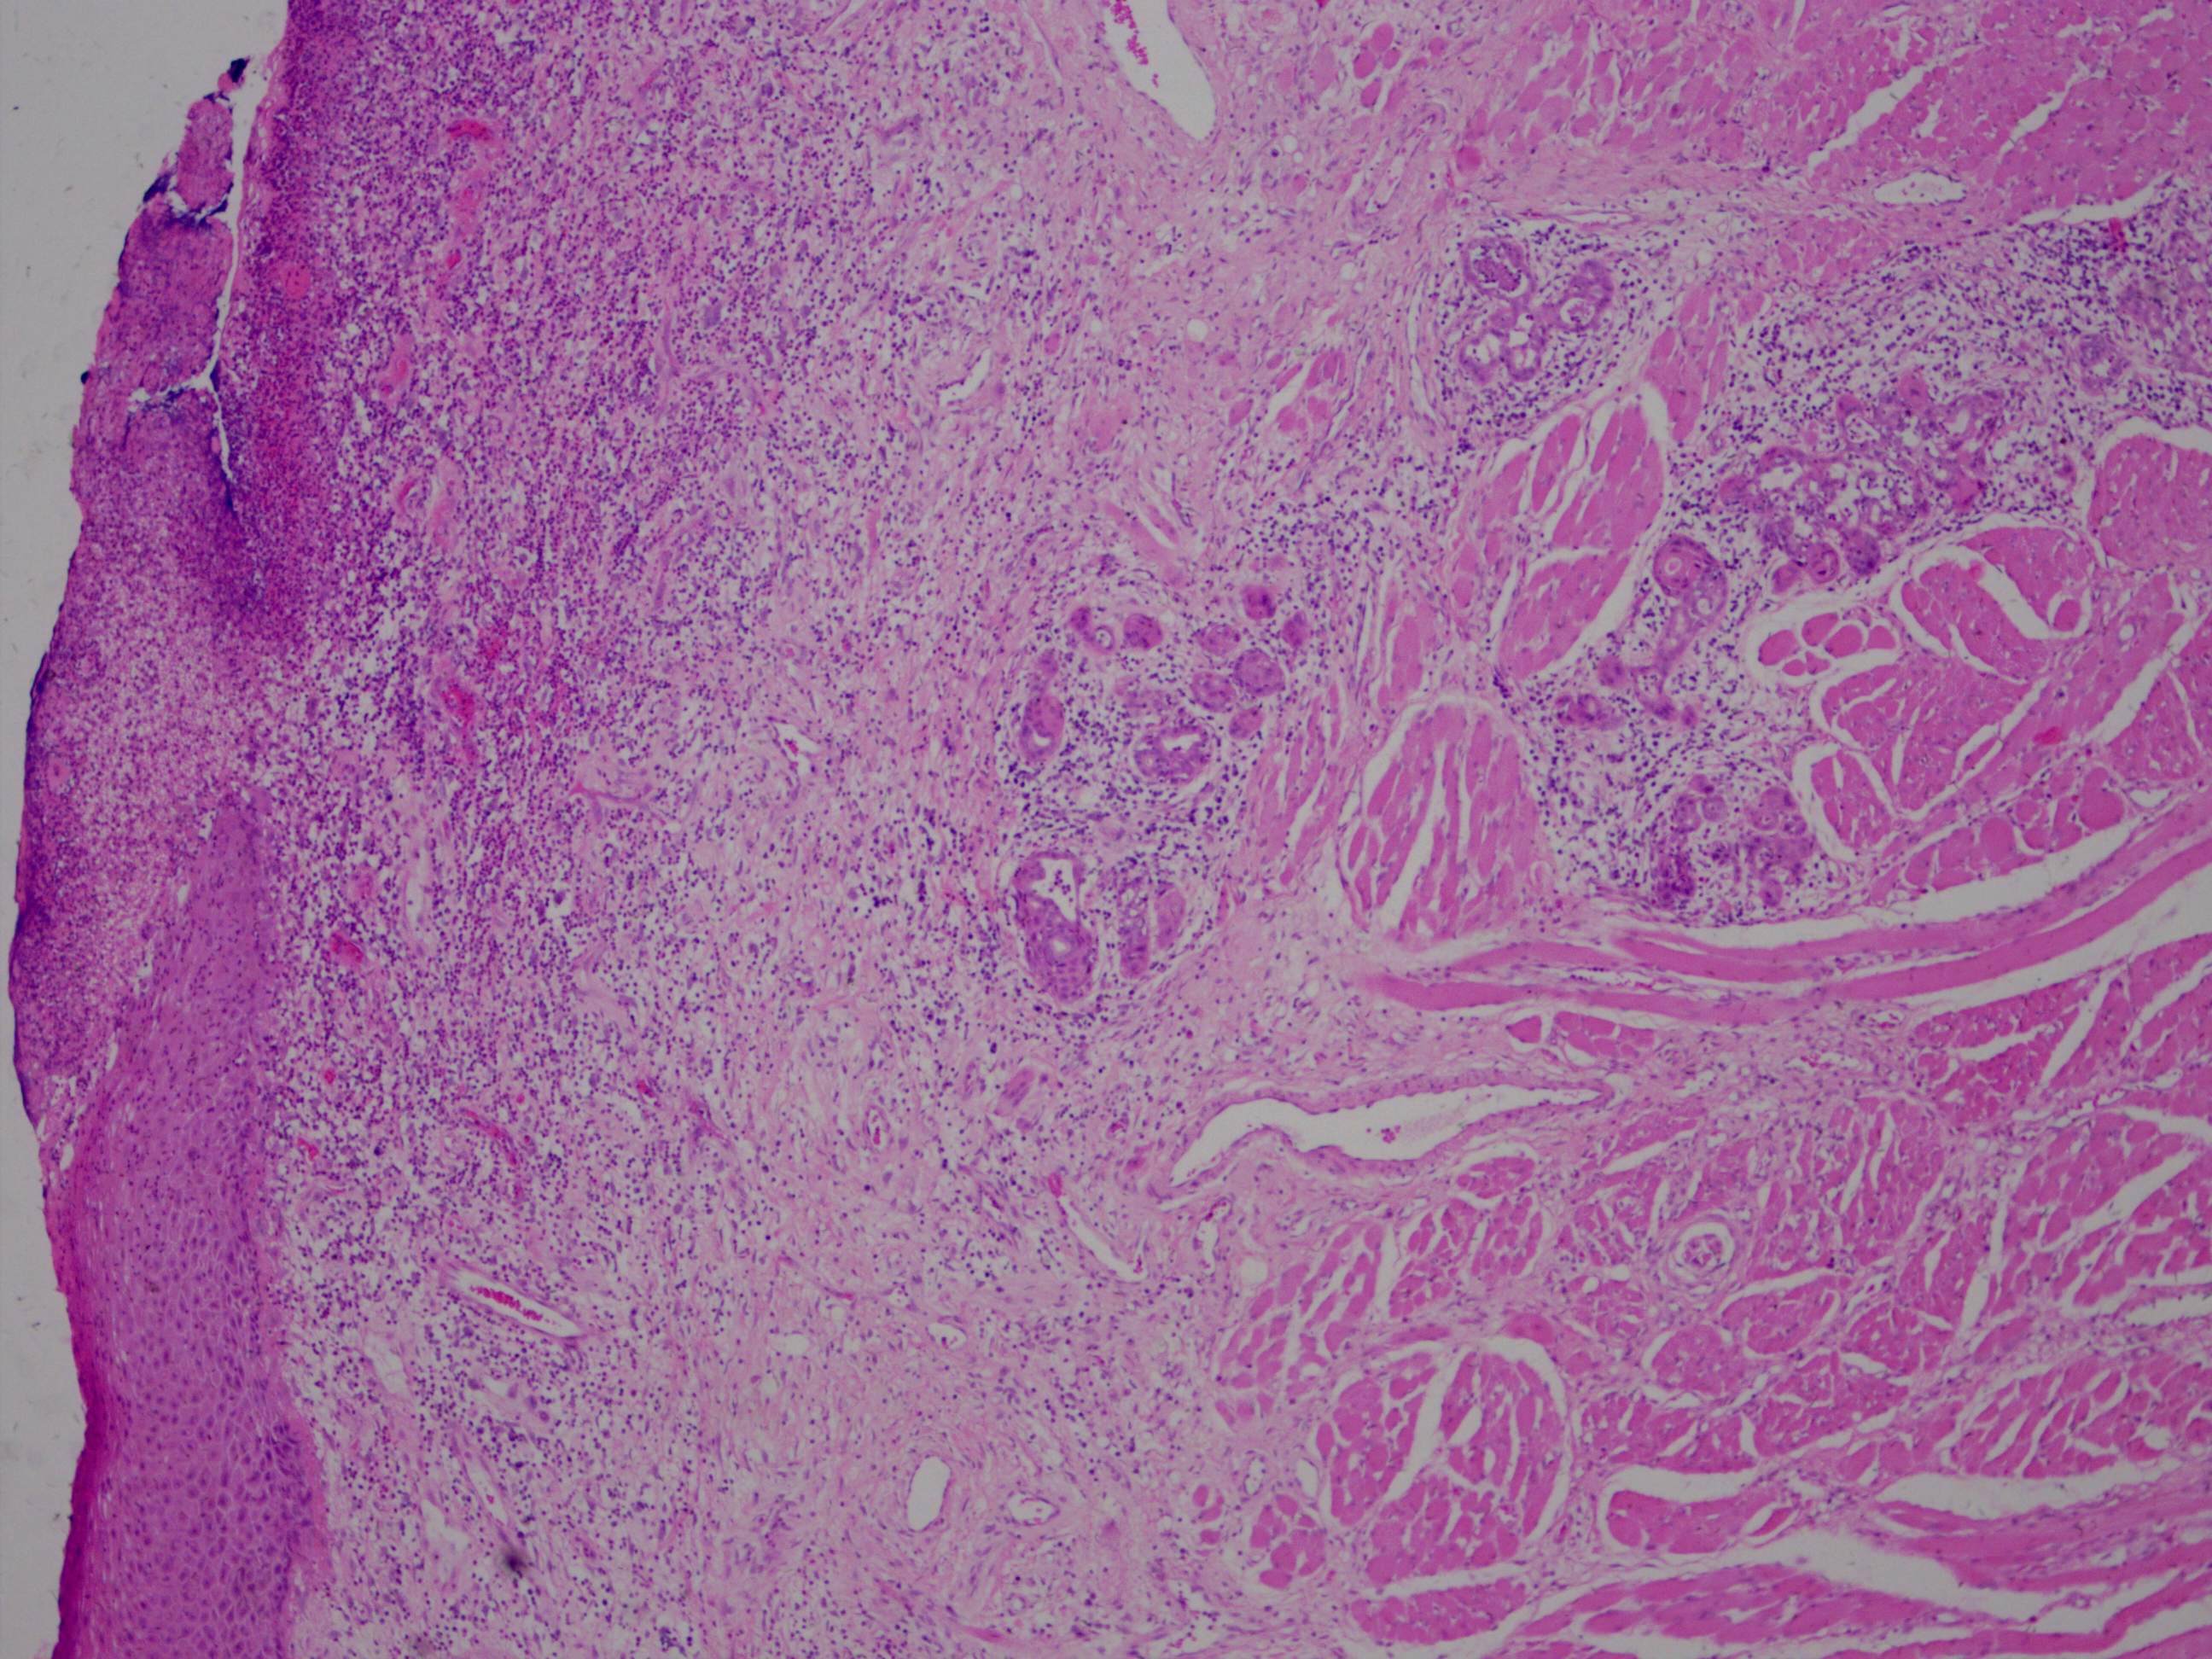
Image 1: H&E stain, total magnification 40×.
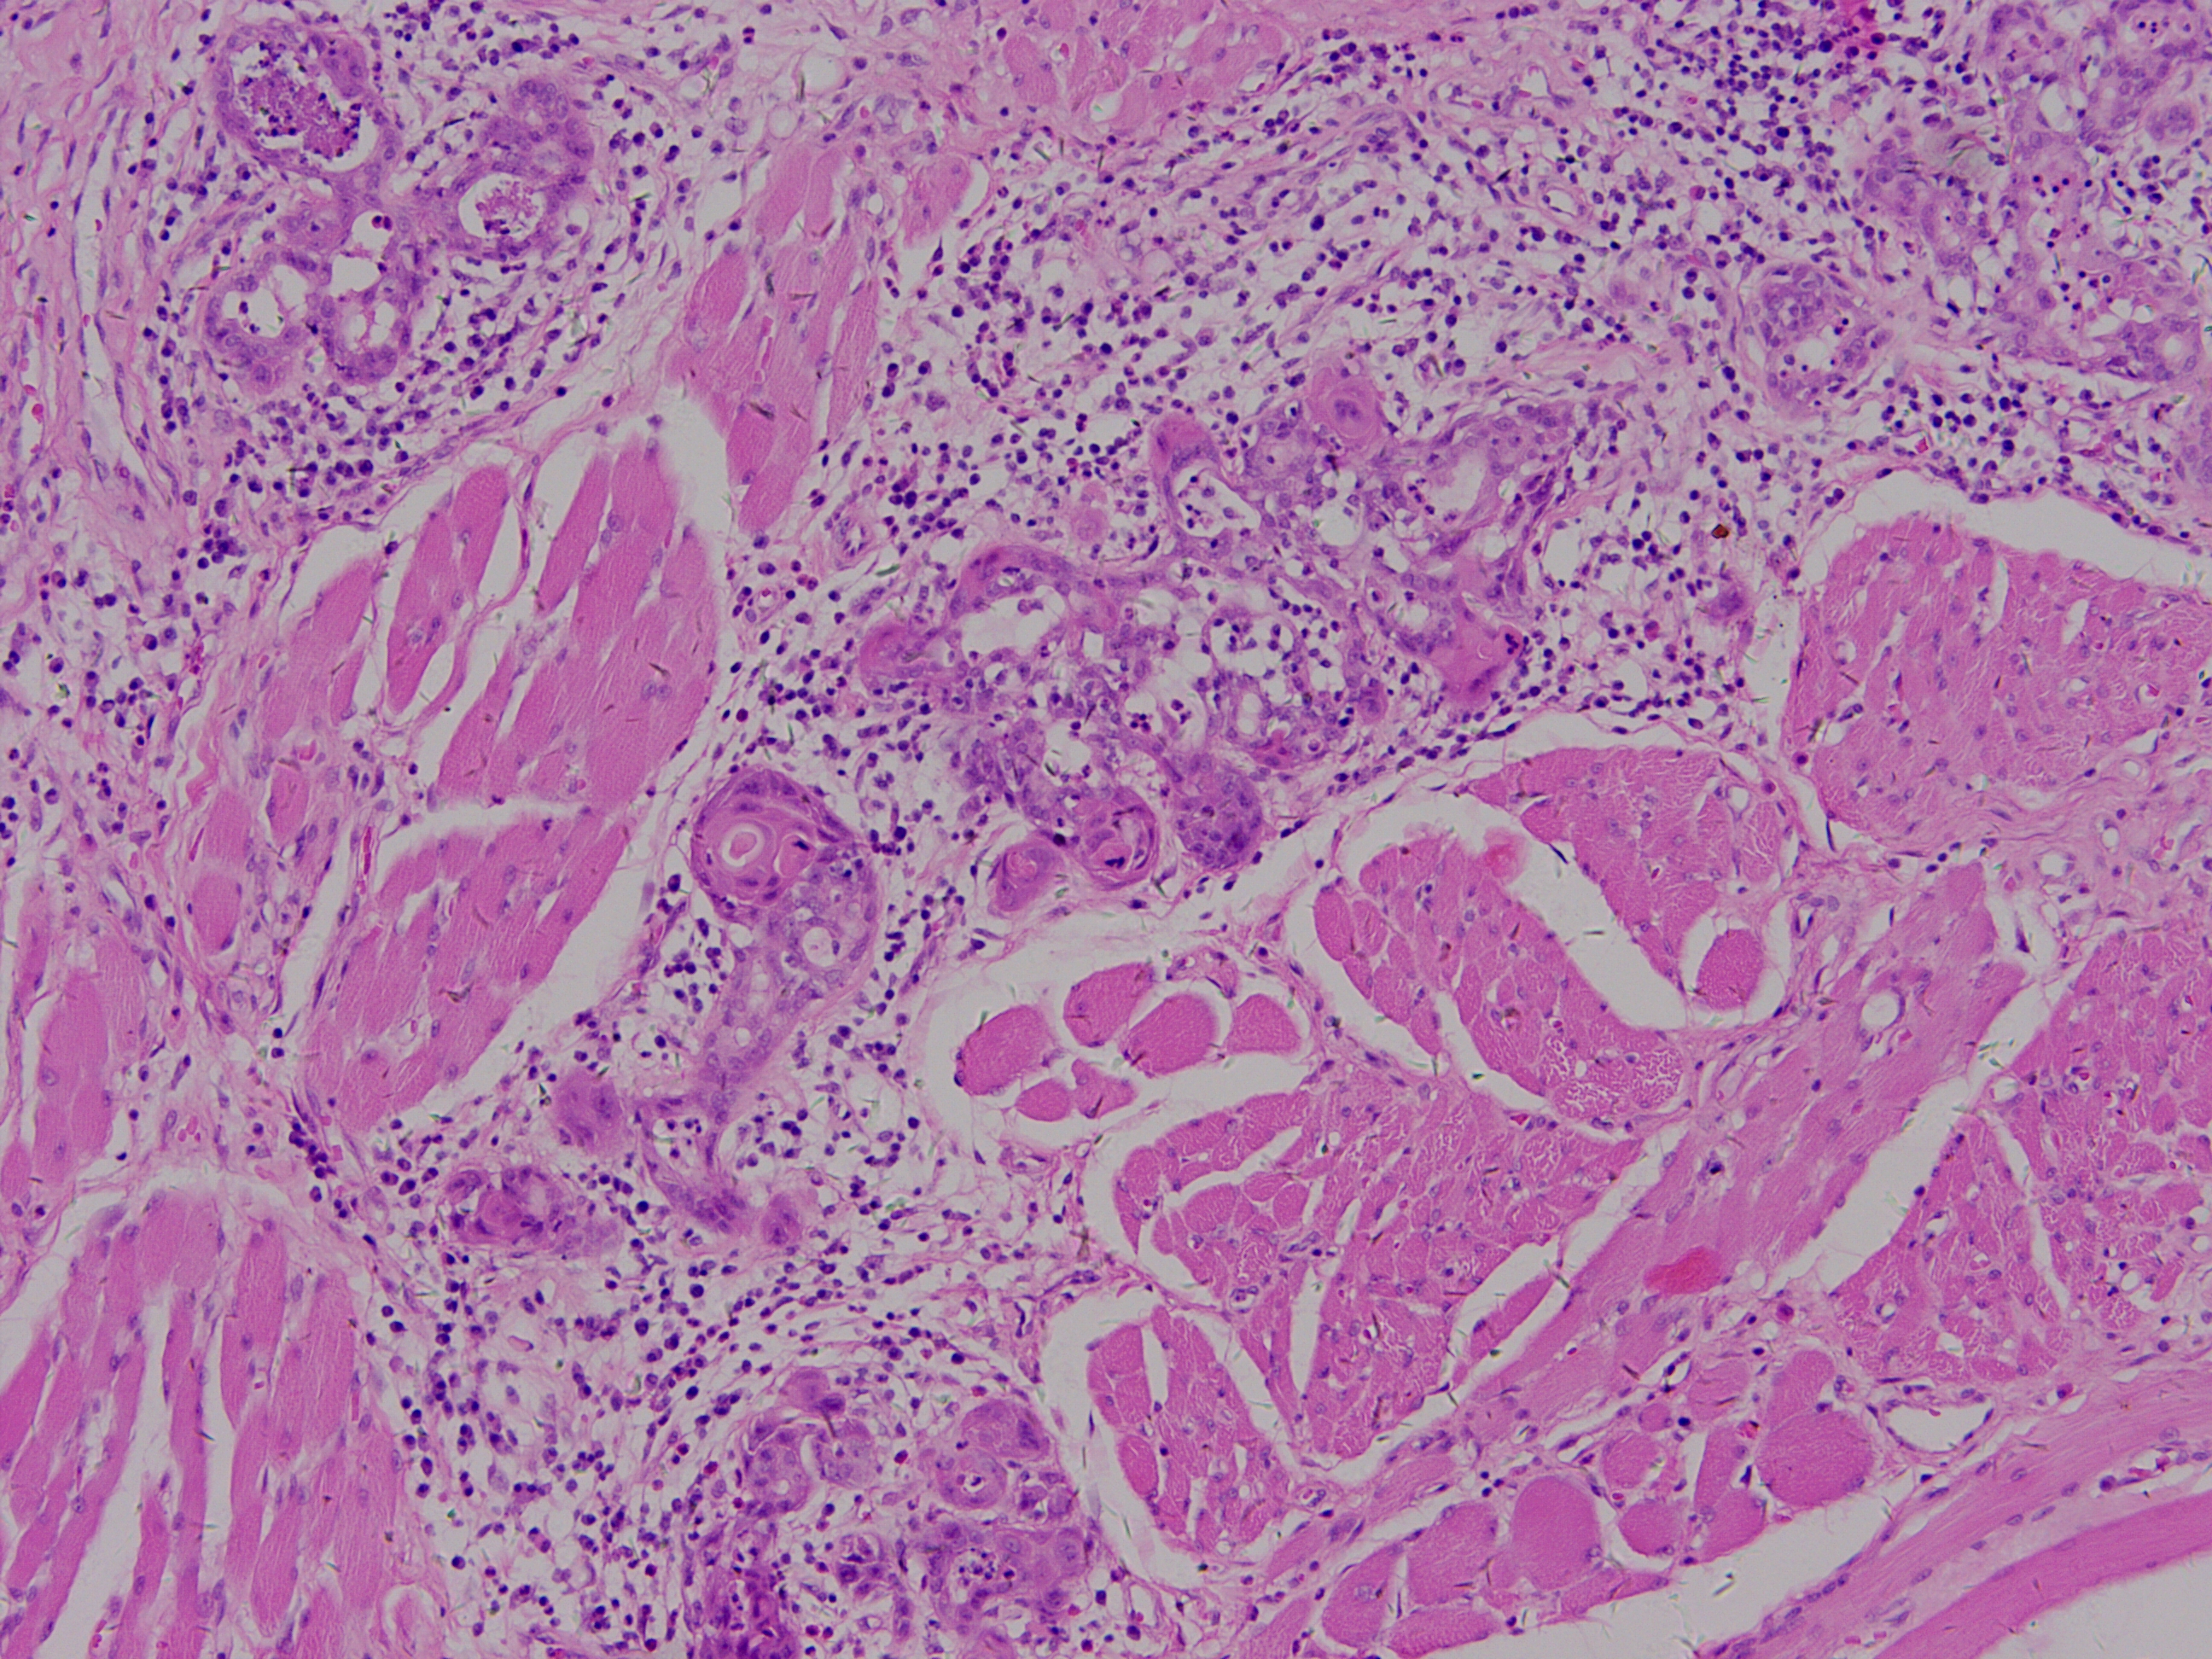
Image 2: H&E stain, total magnification 100×.
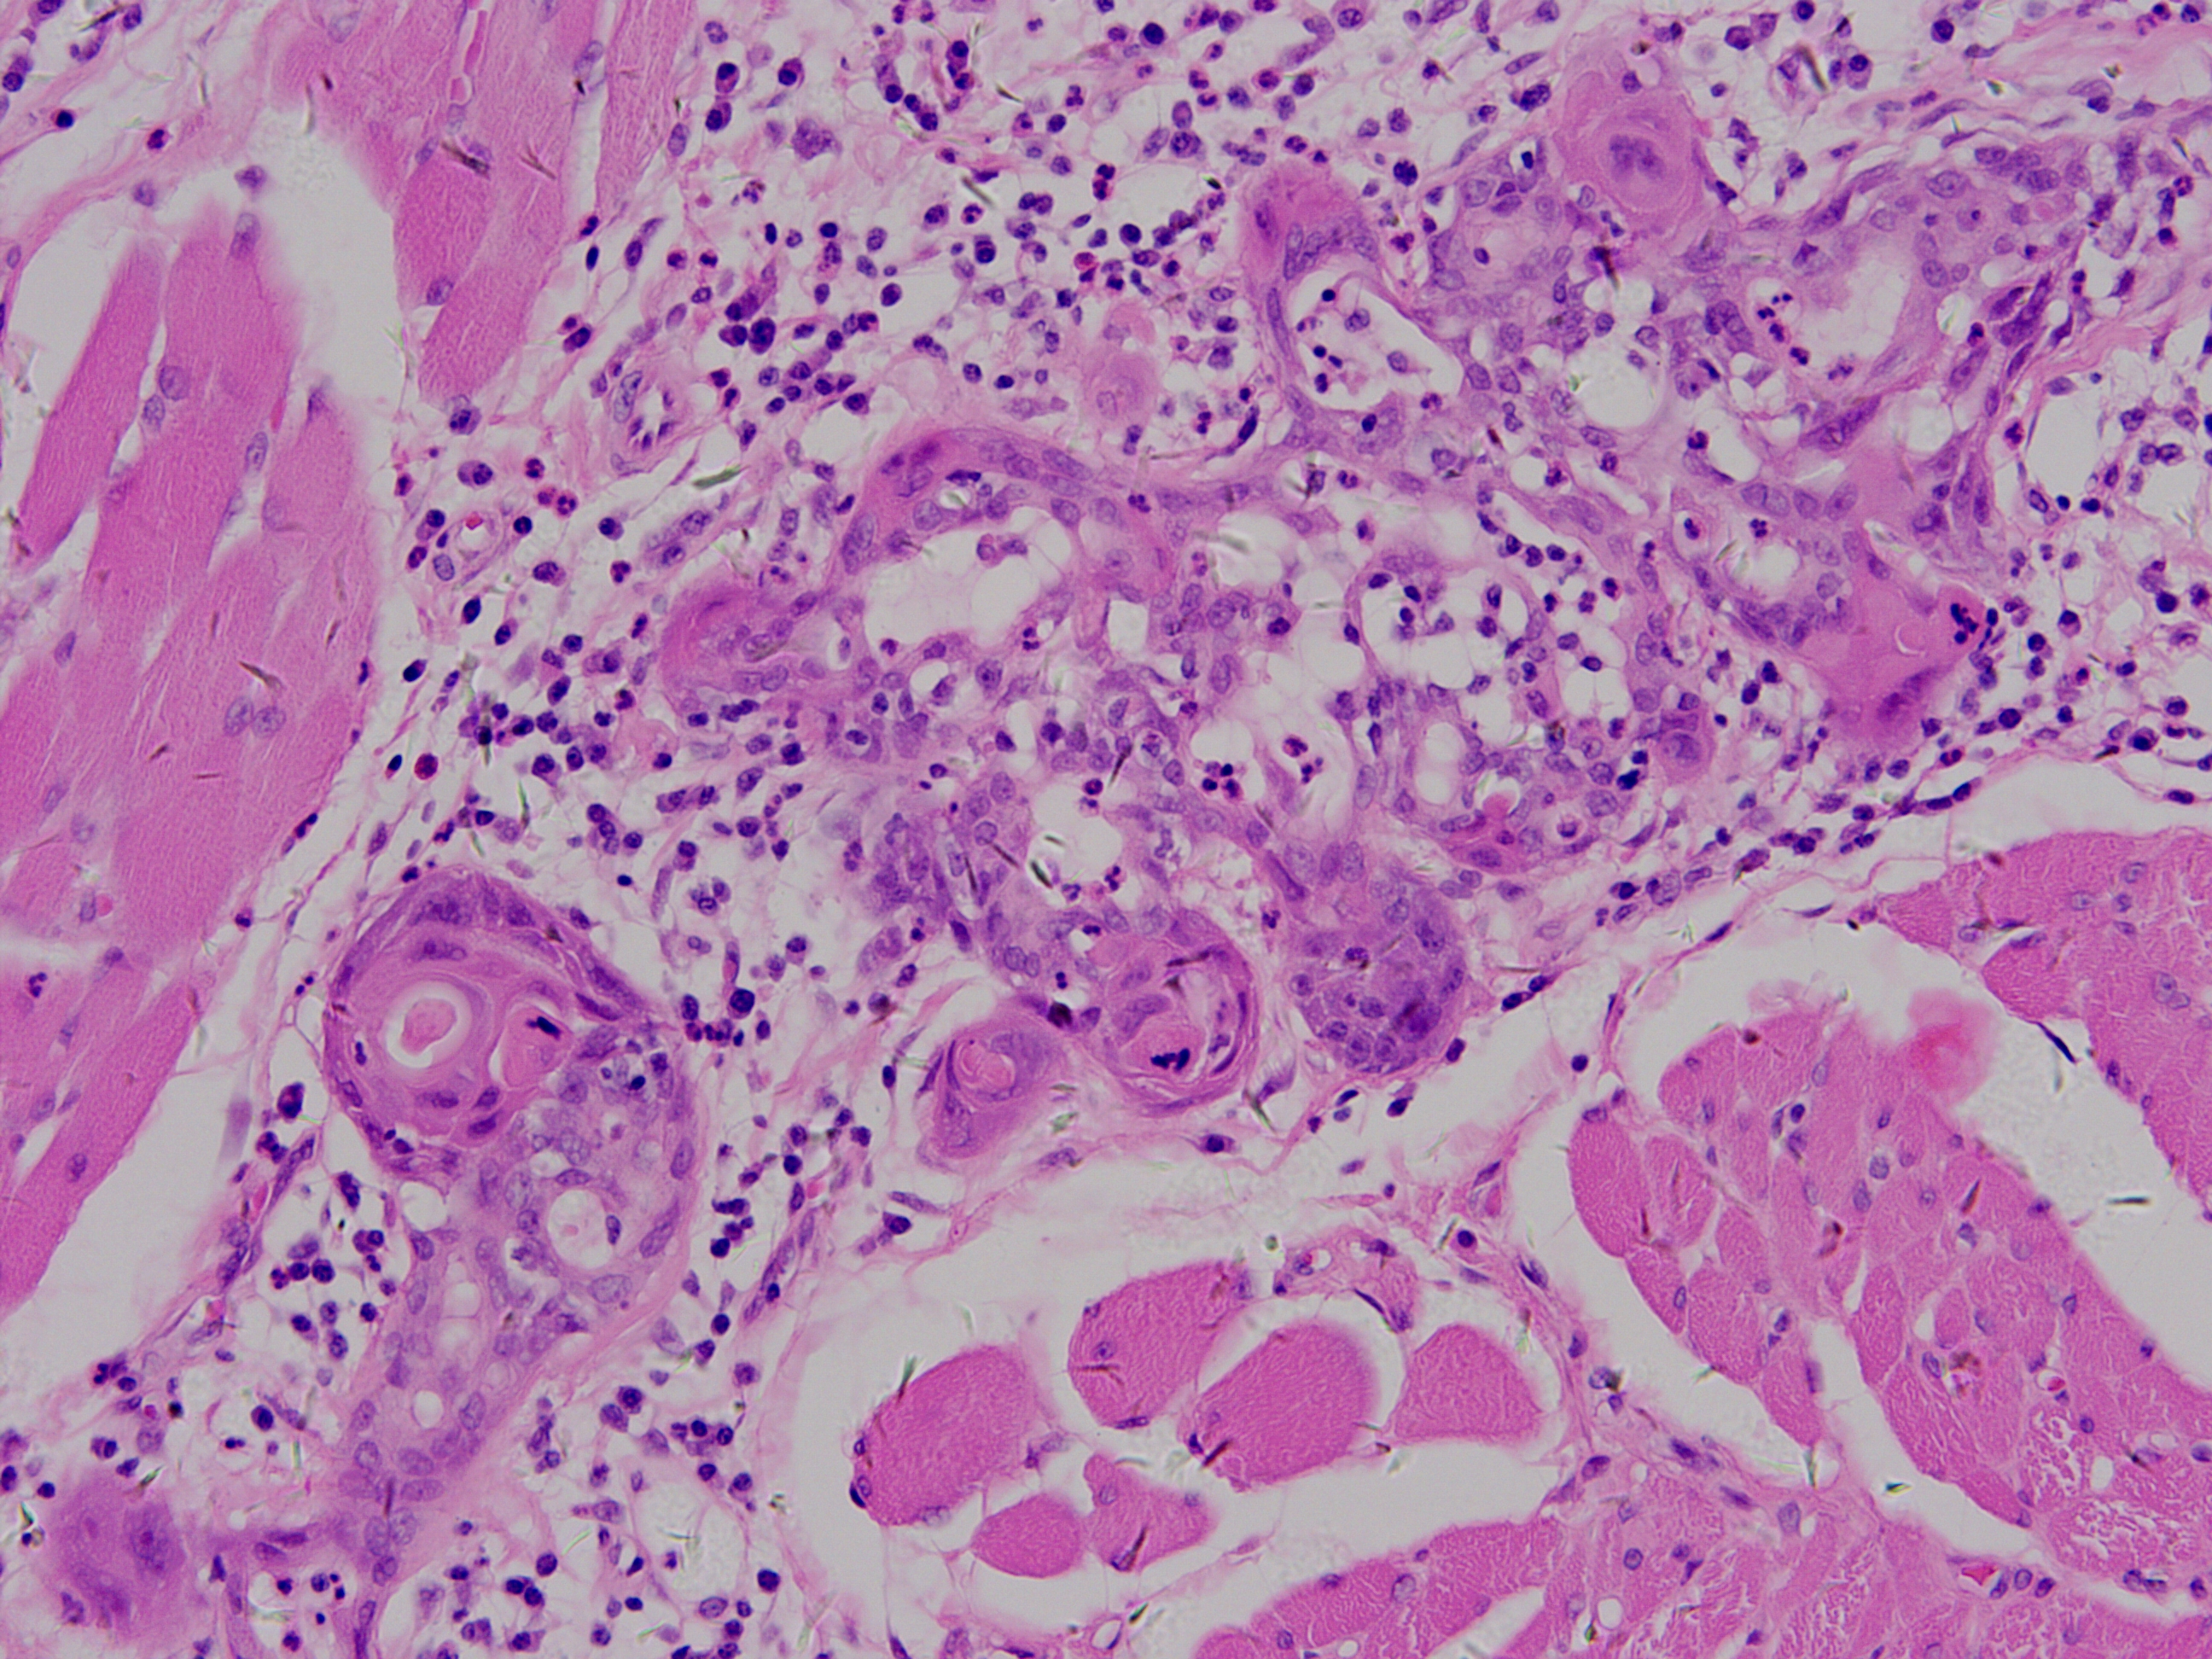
Image 3: H&E stain, total magnification 200×.
Formalin-fixed, paraffin-embedded tissue from the tongue, stained with H&E; three microscope photos from the tumor.
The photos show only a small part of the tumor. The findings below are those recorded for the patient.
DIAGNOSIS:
Well differentiated squamous cell carcinoma (G1).
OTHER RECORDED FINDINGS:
There is no record of intravascular tumor emboli, perineural invasion or lymph node metastasis. The resection margin was recorded as negative.